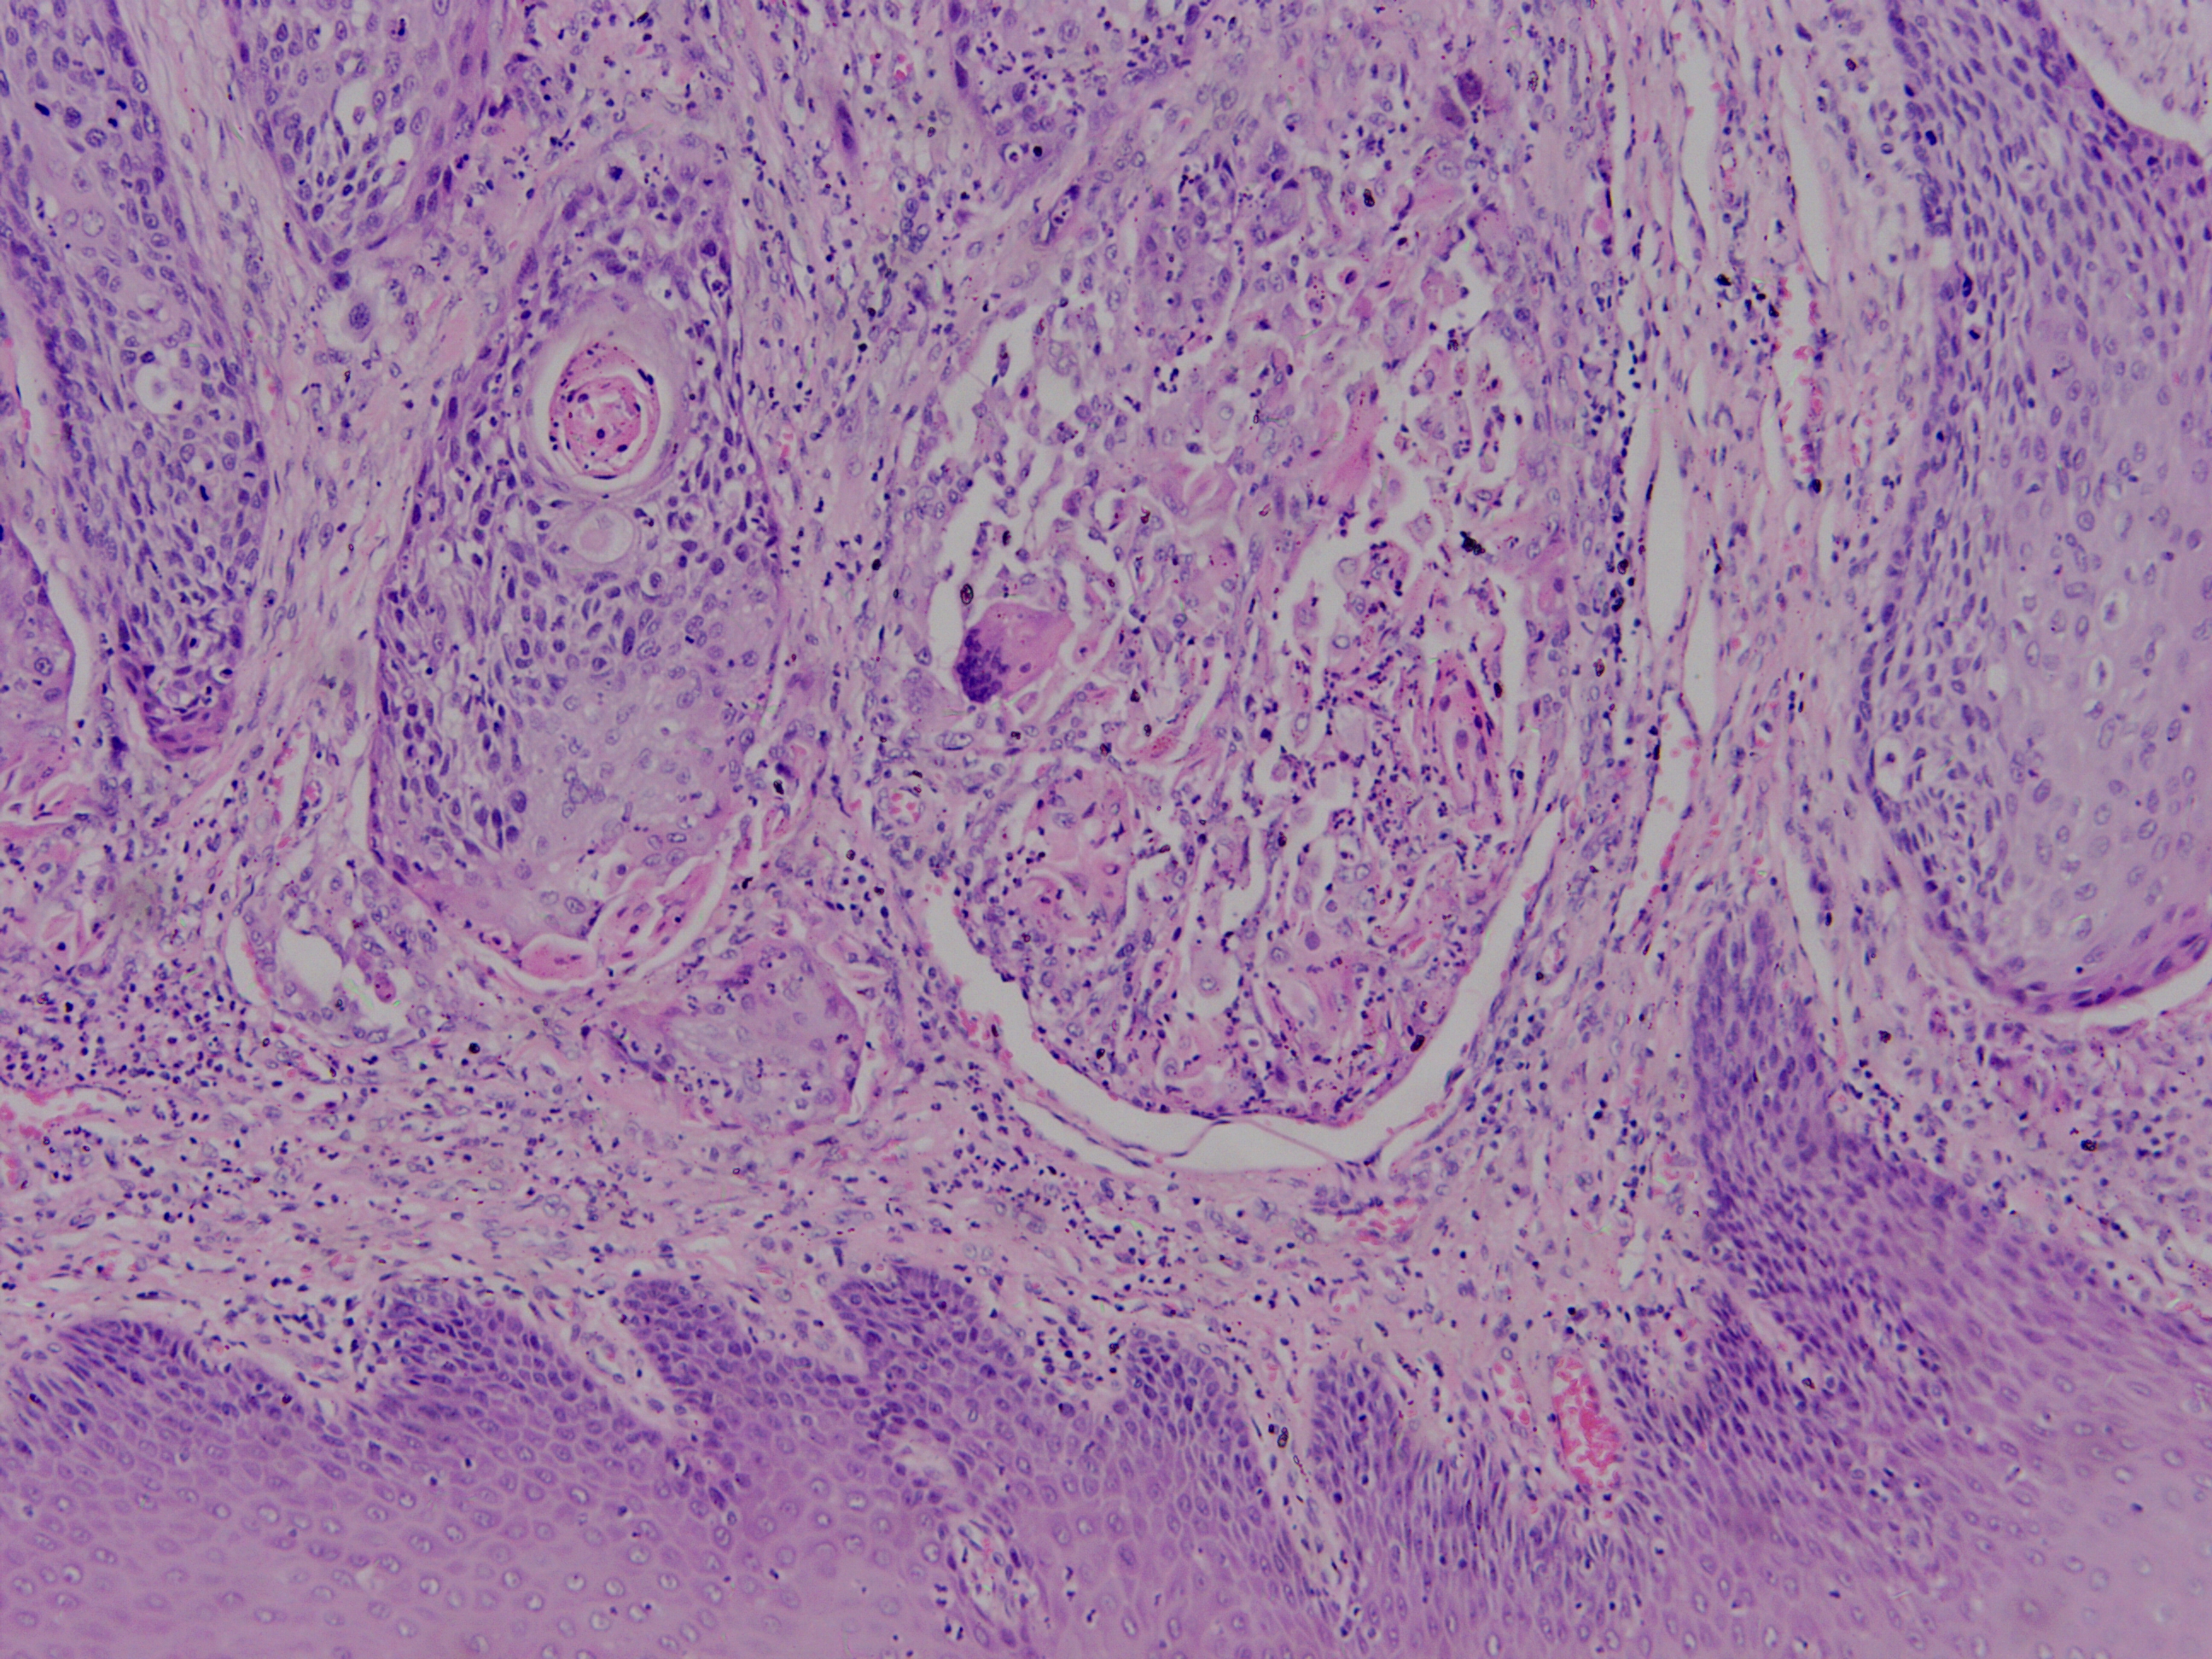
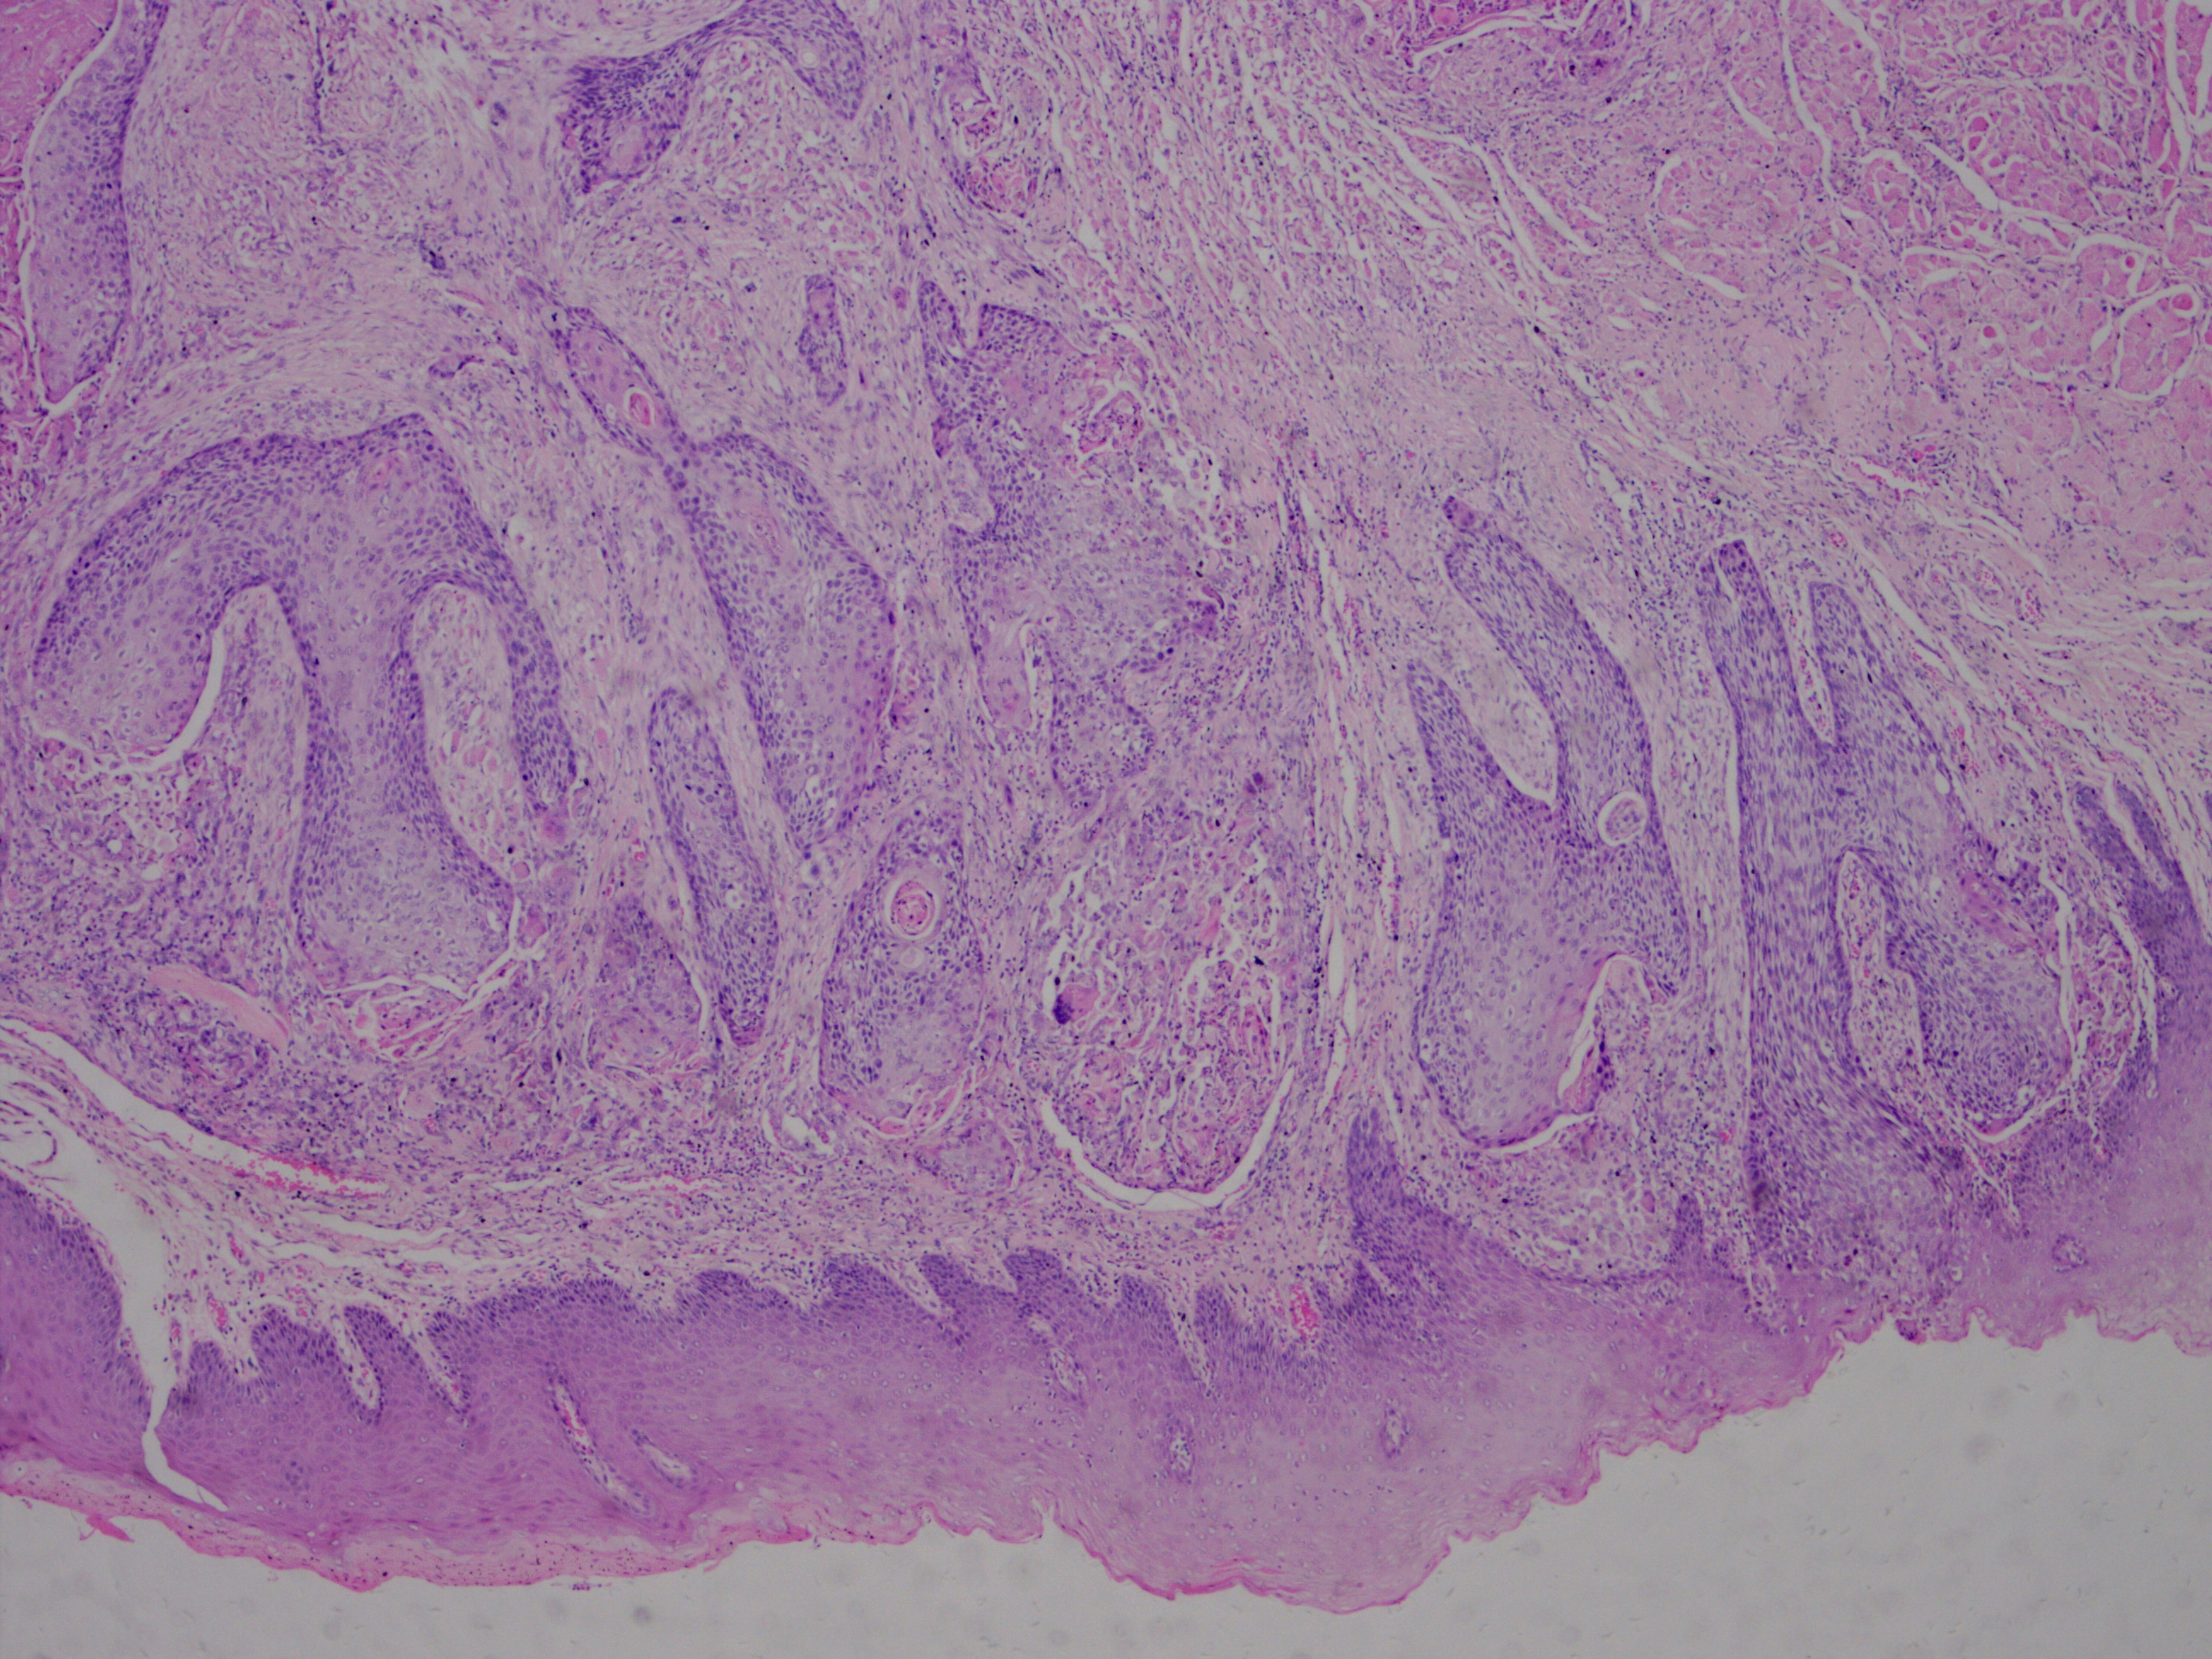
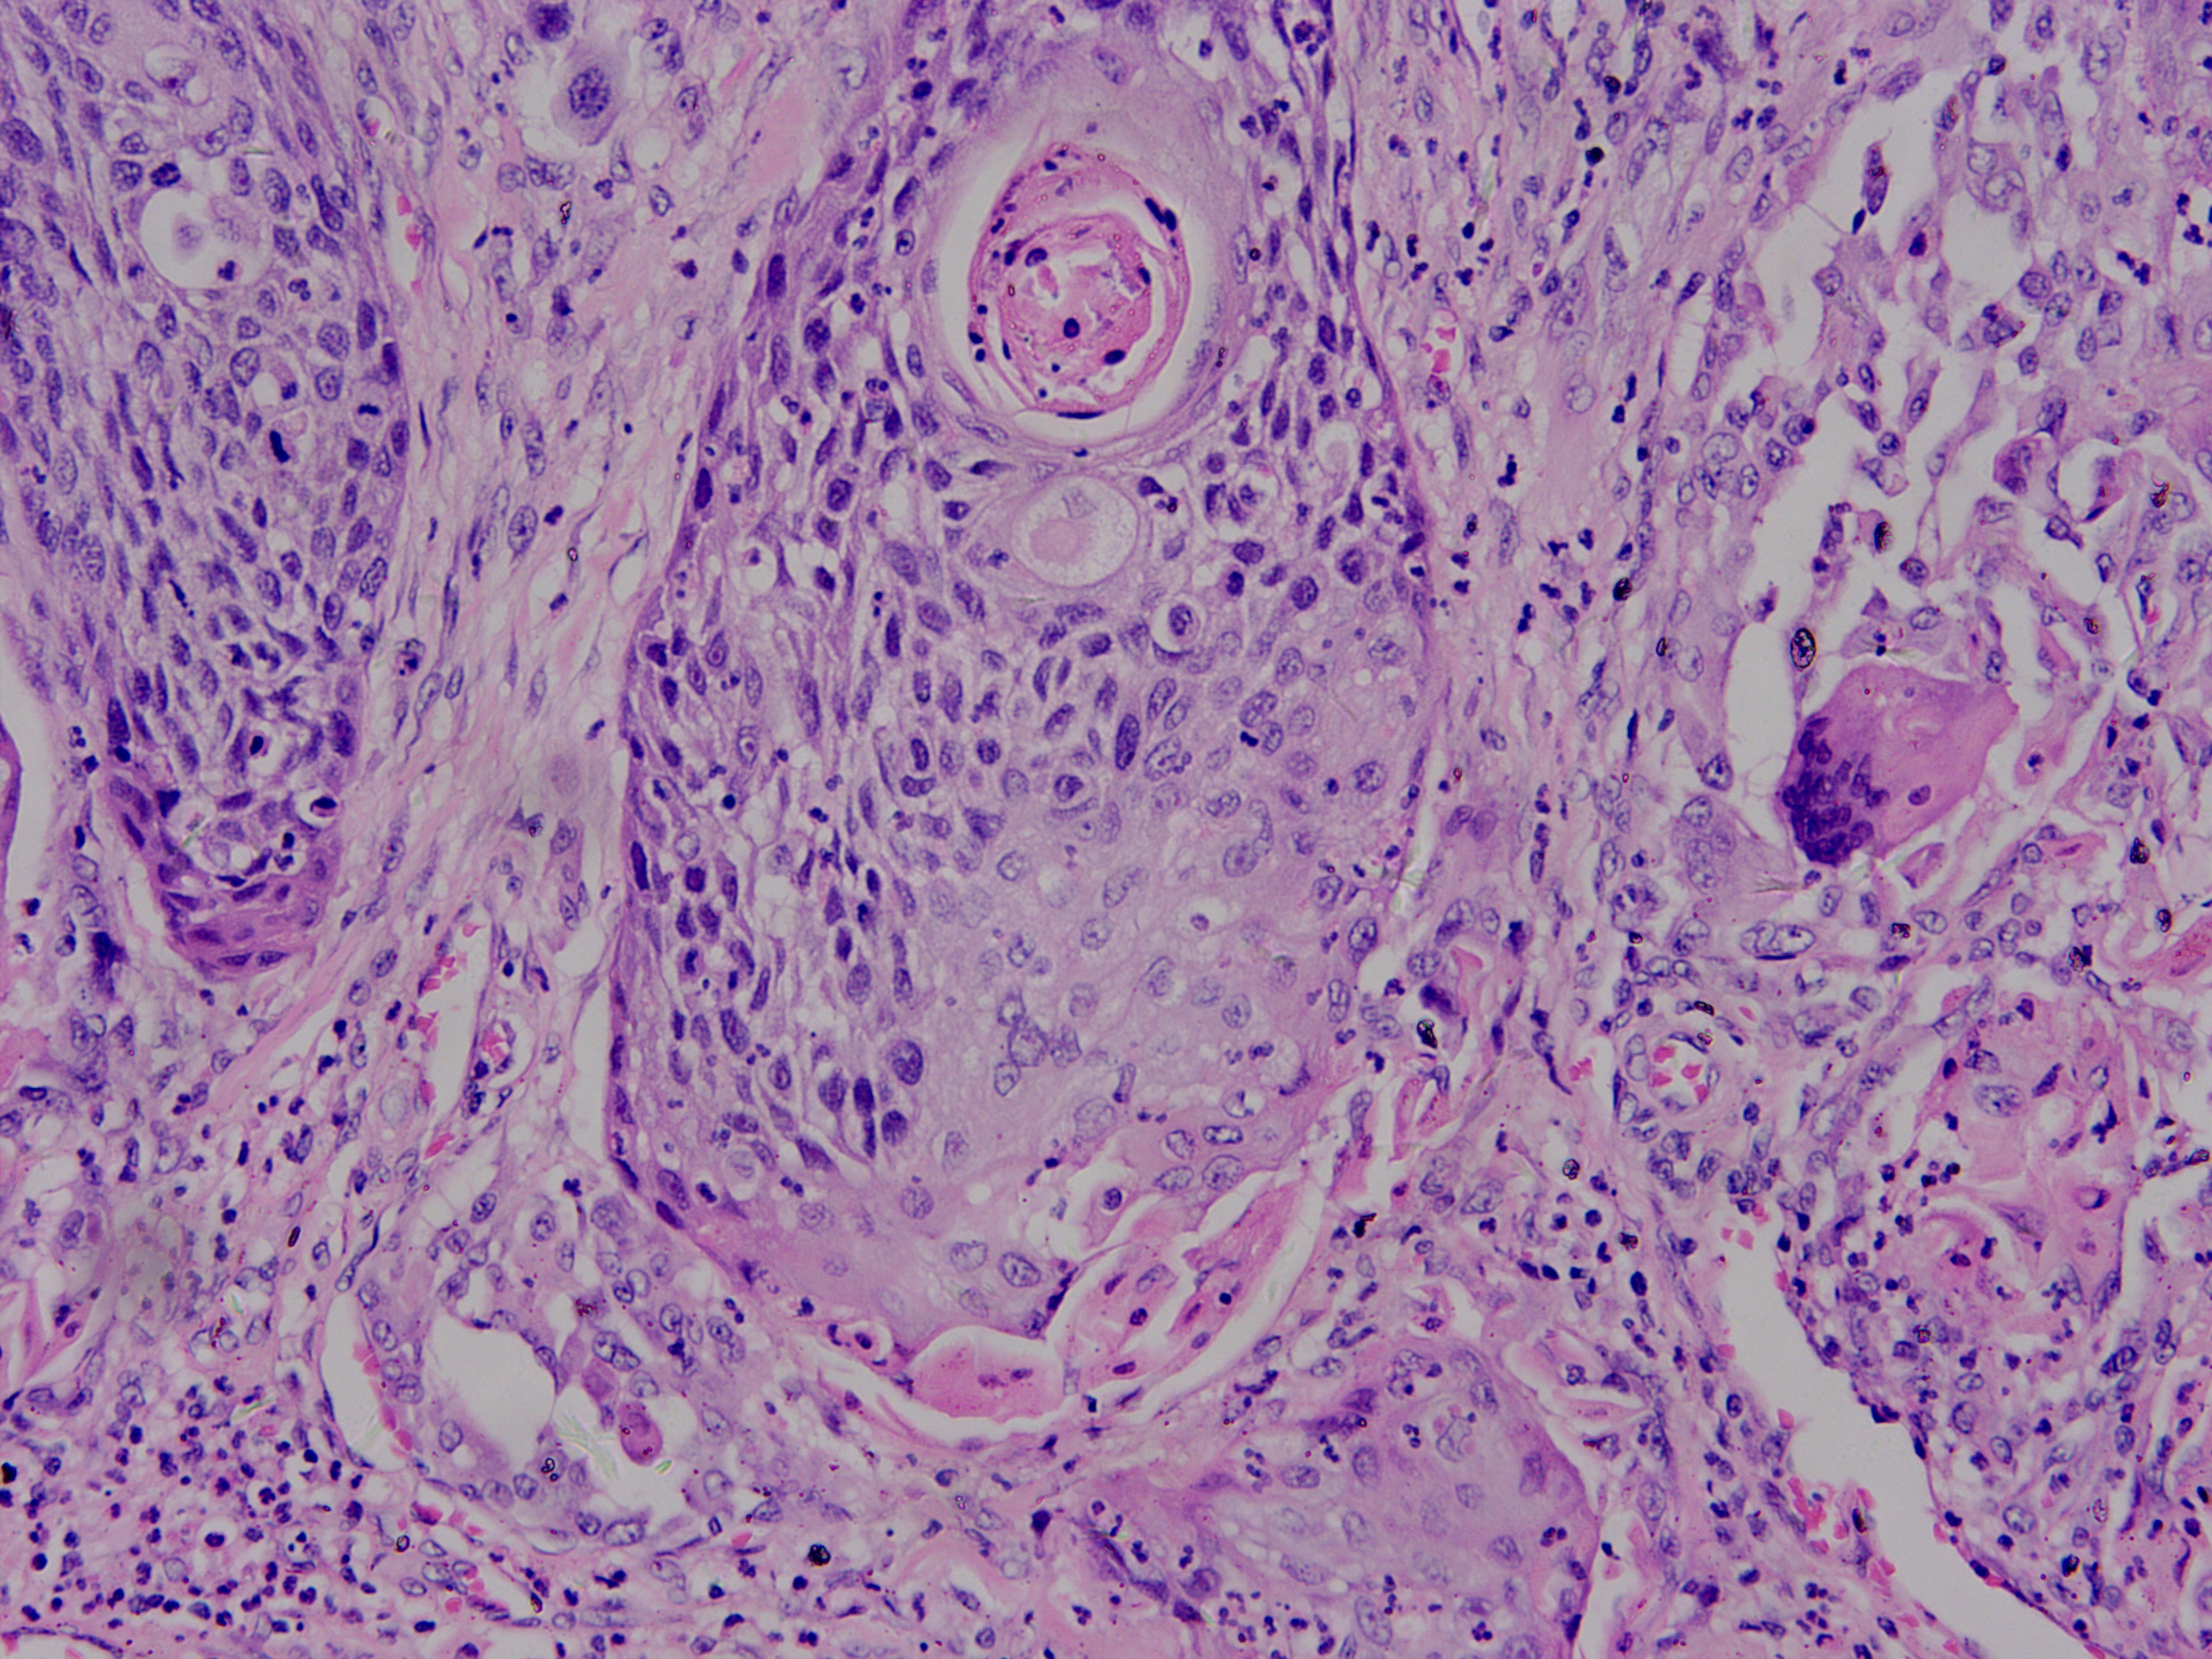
Formalin-fixed, paraffin-embedded tissue from the oropharynx or palate, stained with H&E; three views of one area from the lesion at original magnifications of x100, x40 and x200, in that order.
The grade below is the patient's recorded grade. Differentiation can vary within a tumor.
The recorded diagnosis is squamous cell carcinoma, moderately differentiated.